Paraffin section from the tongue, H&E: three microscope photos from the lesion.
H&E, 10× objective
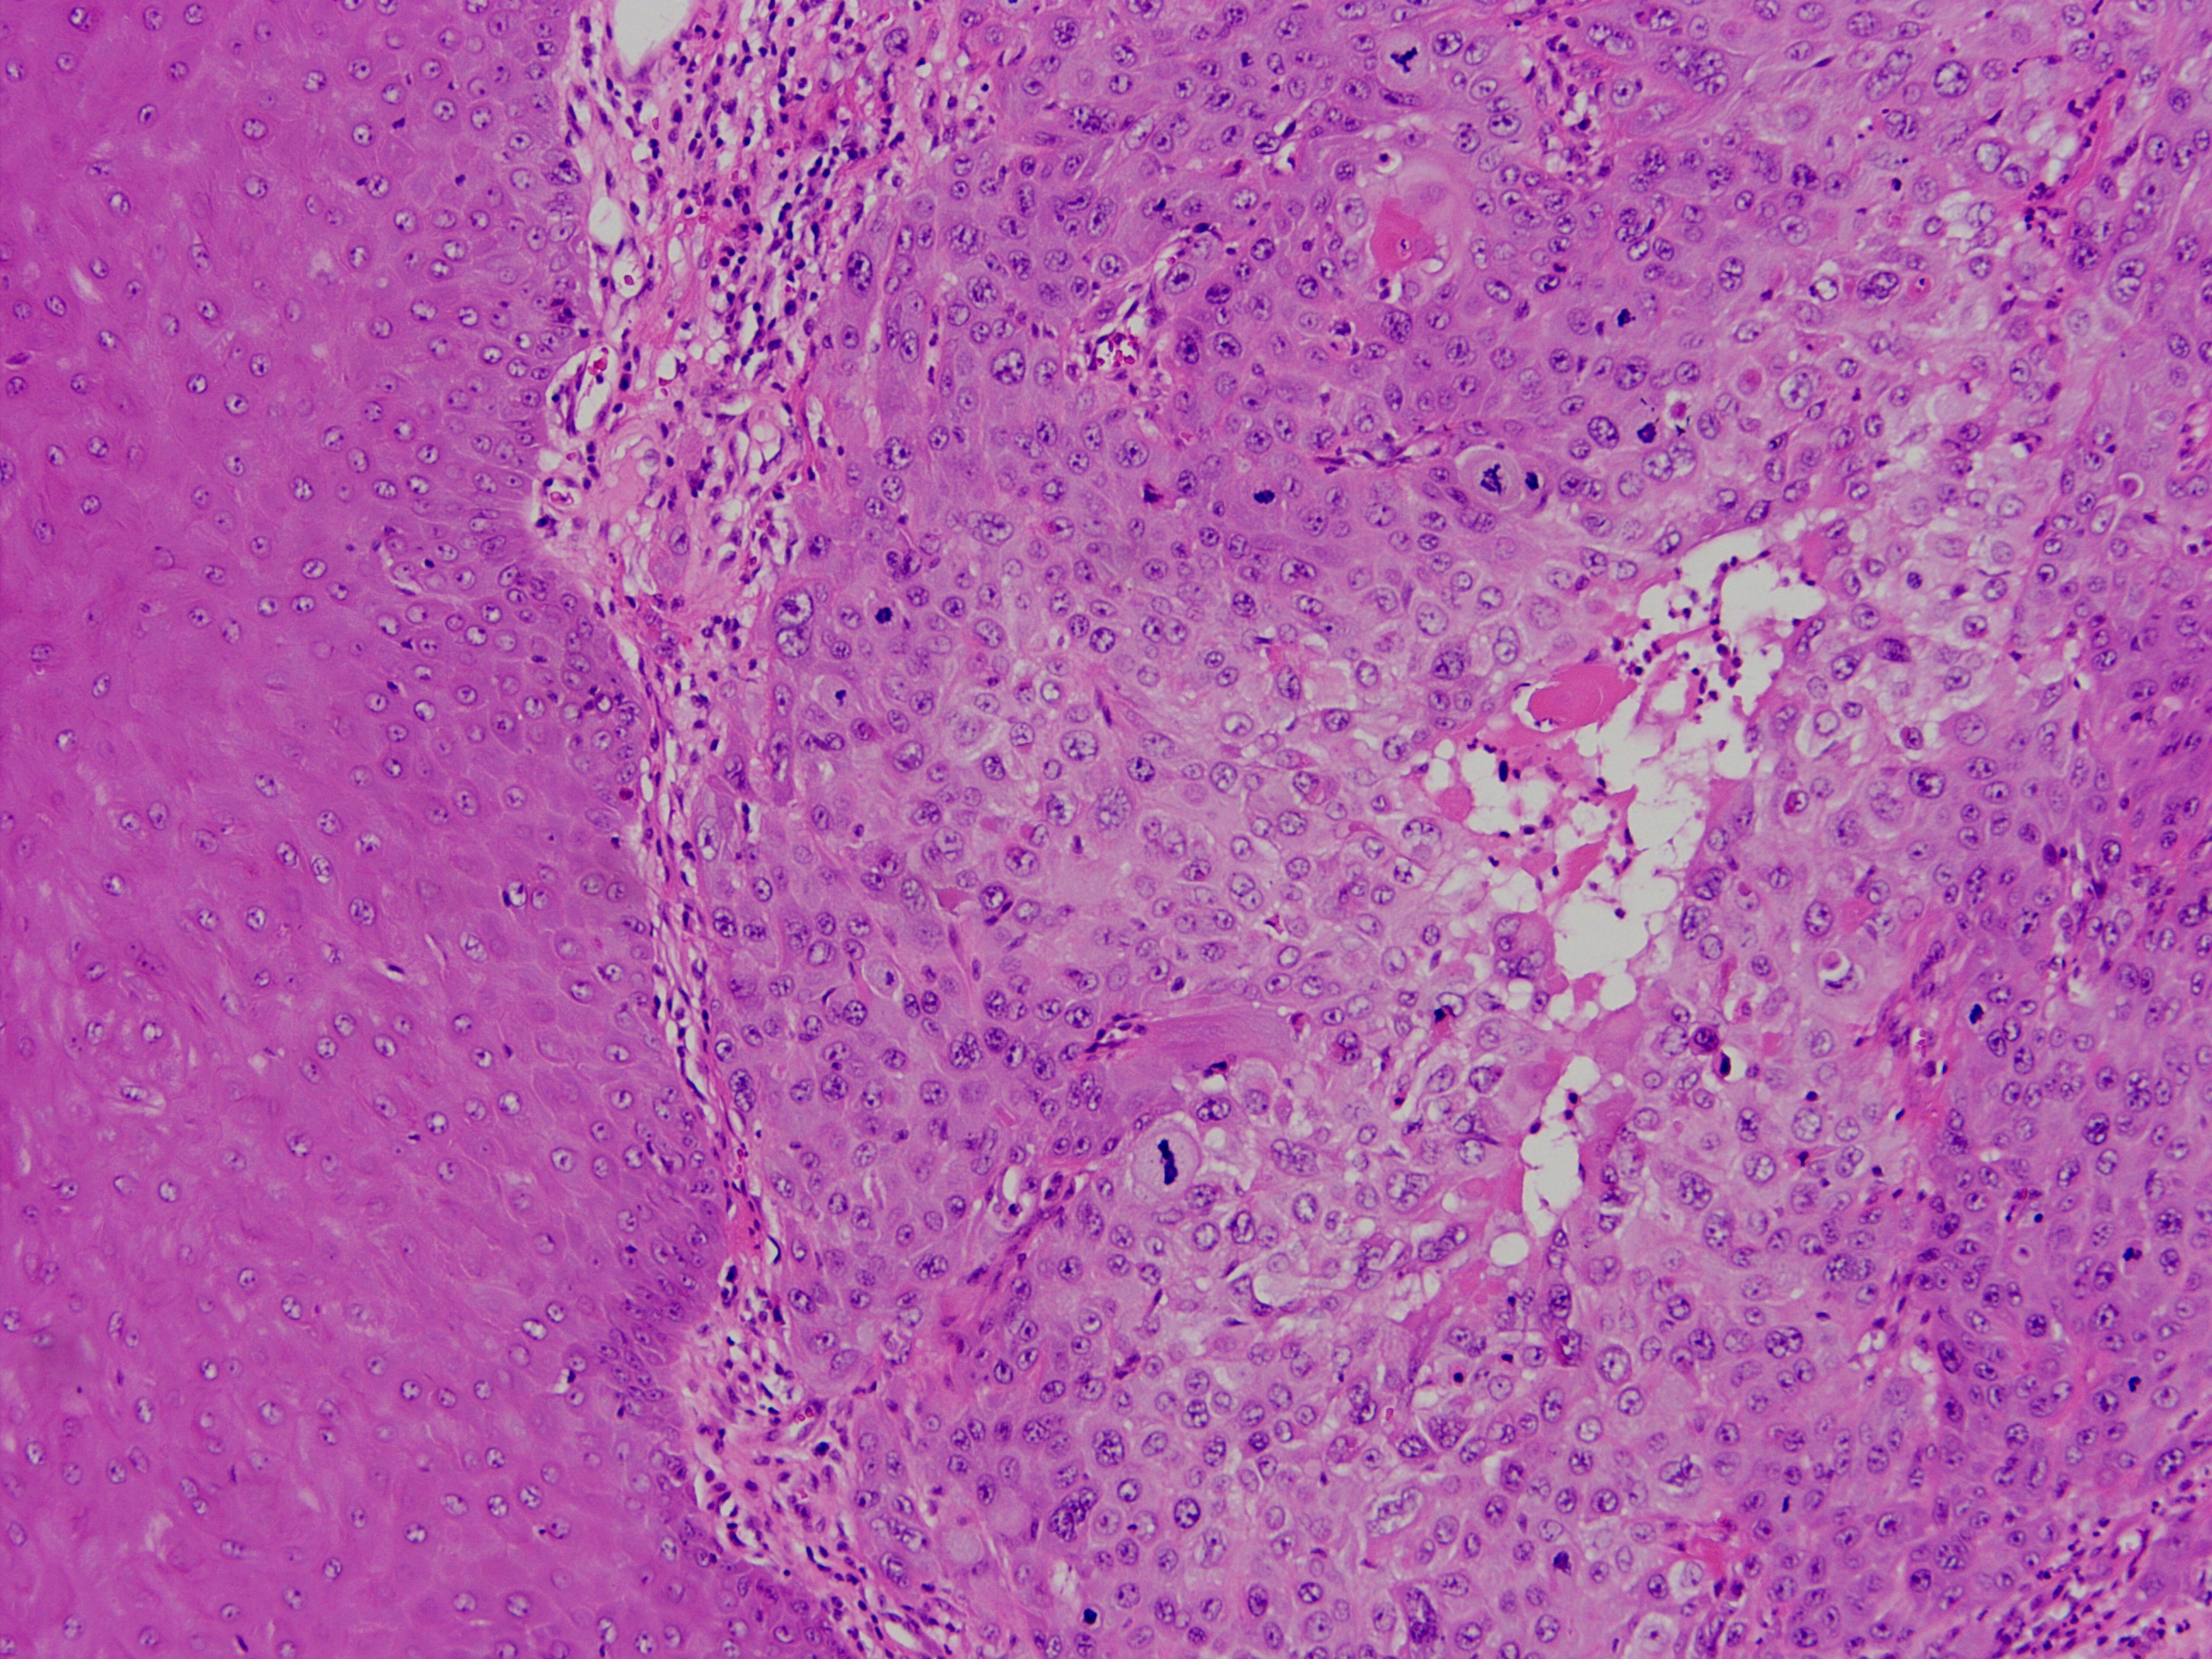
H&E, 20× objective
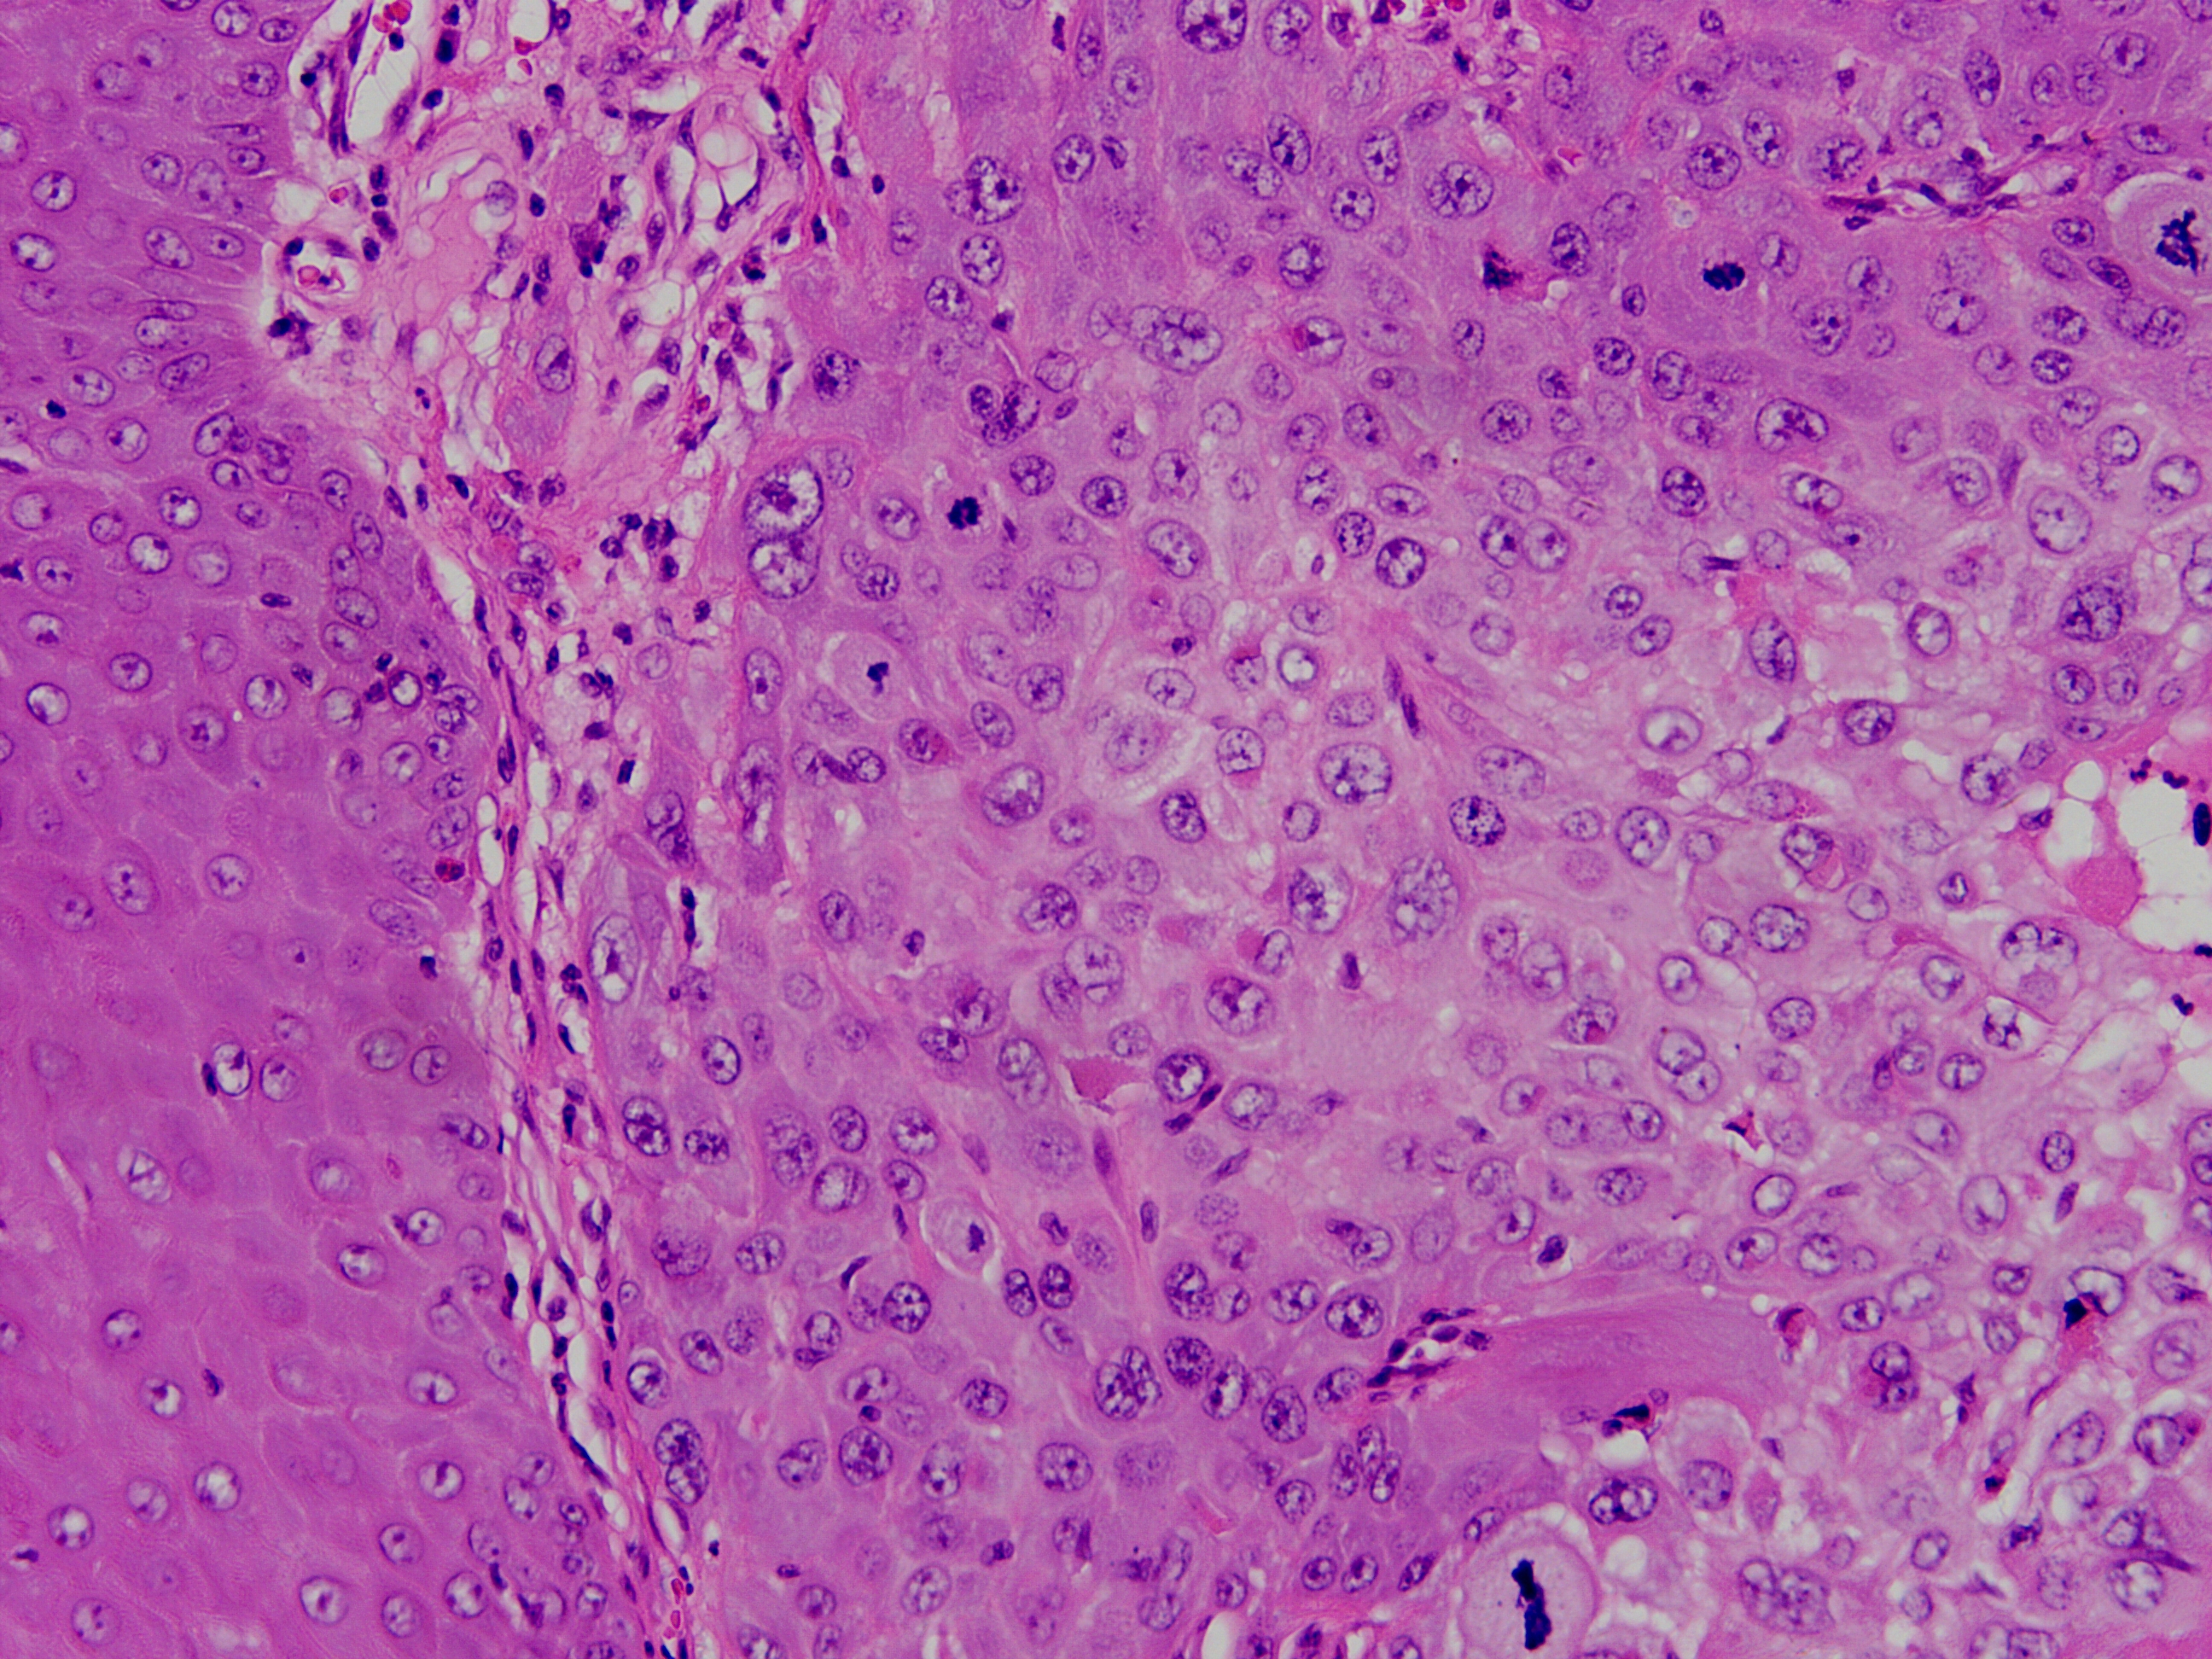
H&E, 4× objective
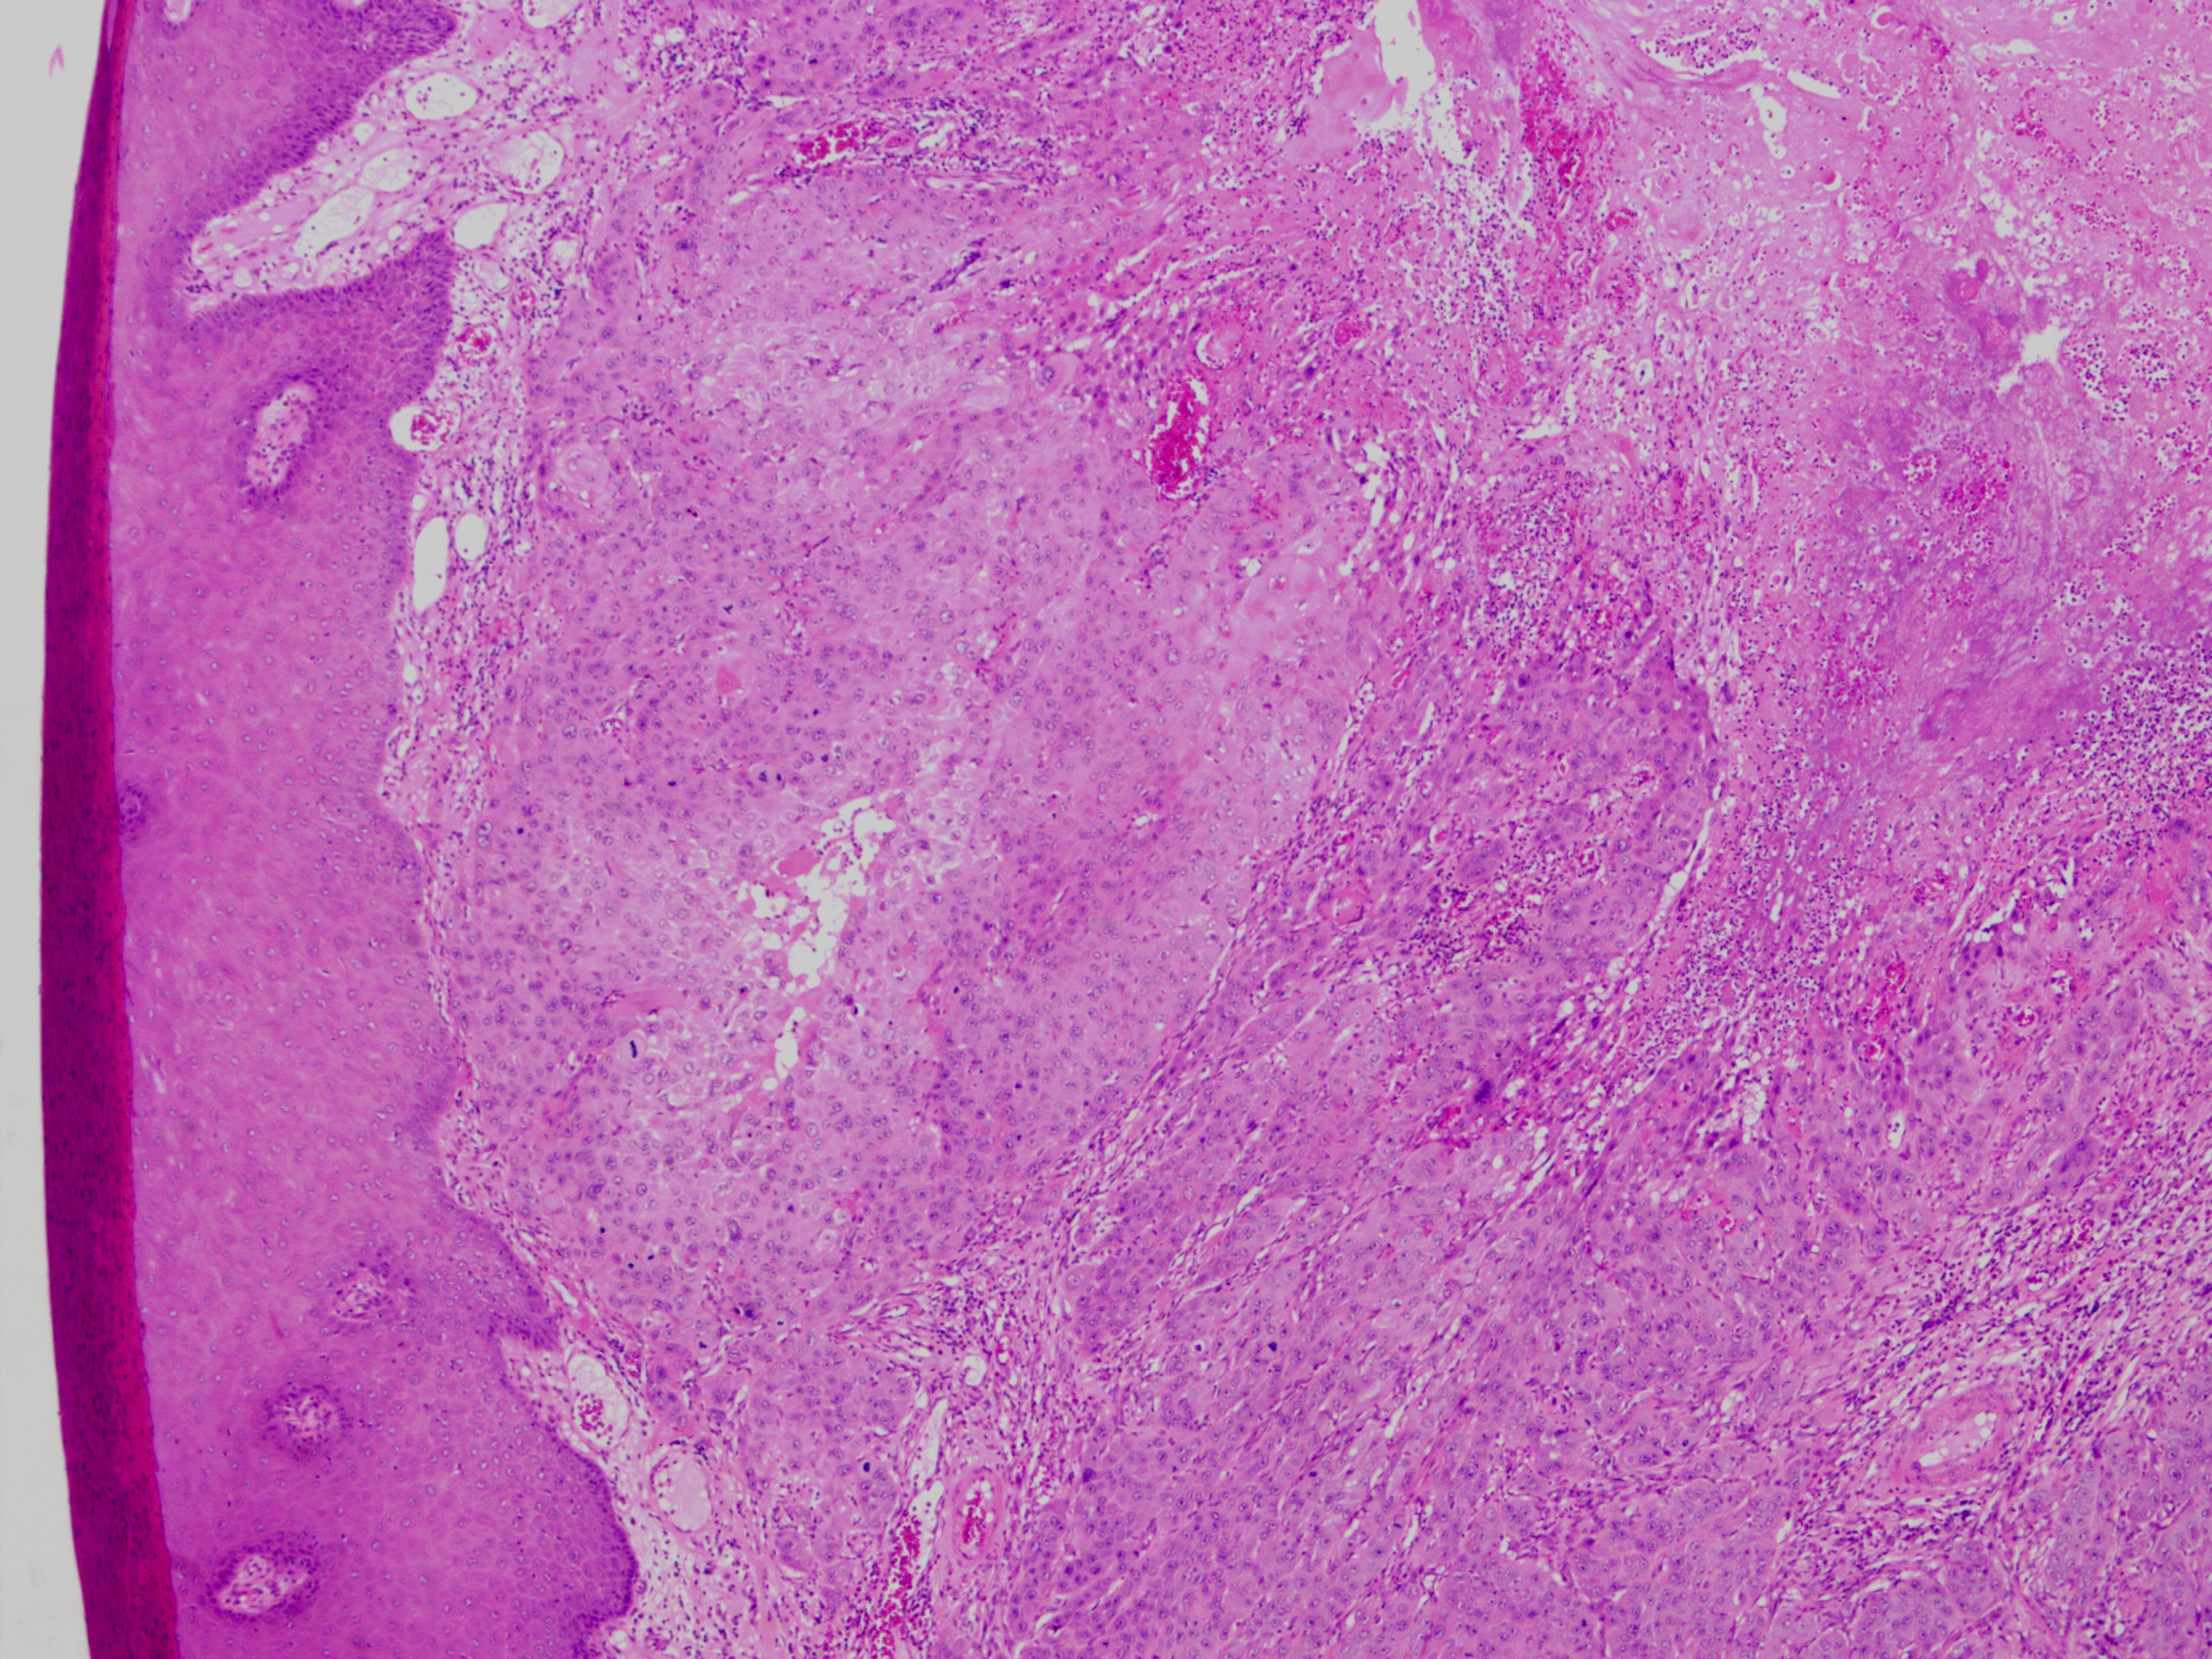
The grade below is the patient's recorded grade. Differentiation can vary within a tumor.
{"diagnosis": "squamous cell carcinoma", "differentiation": "moderately differentiated"}